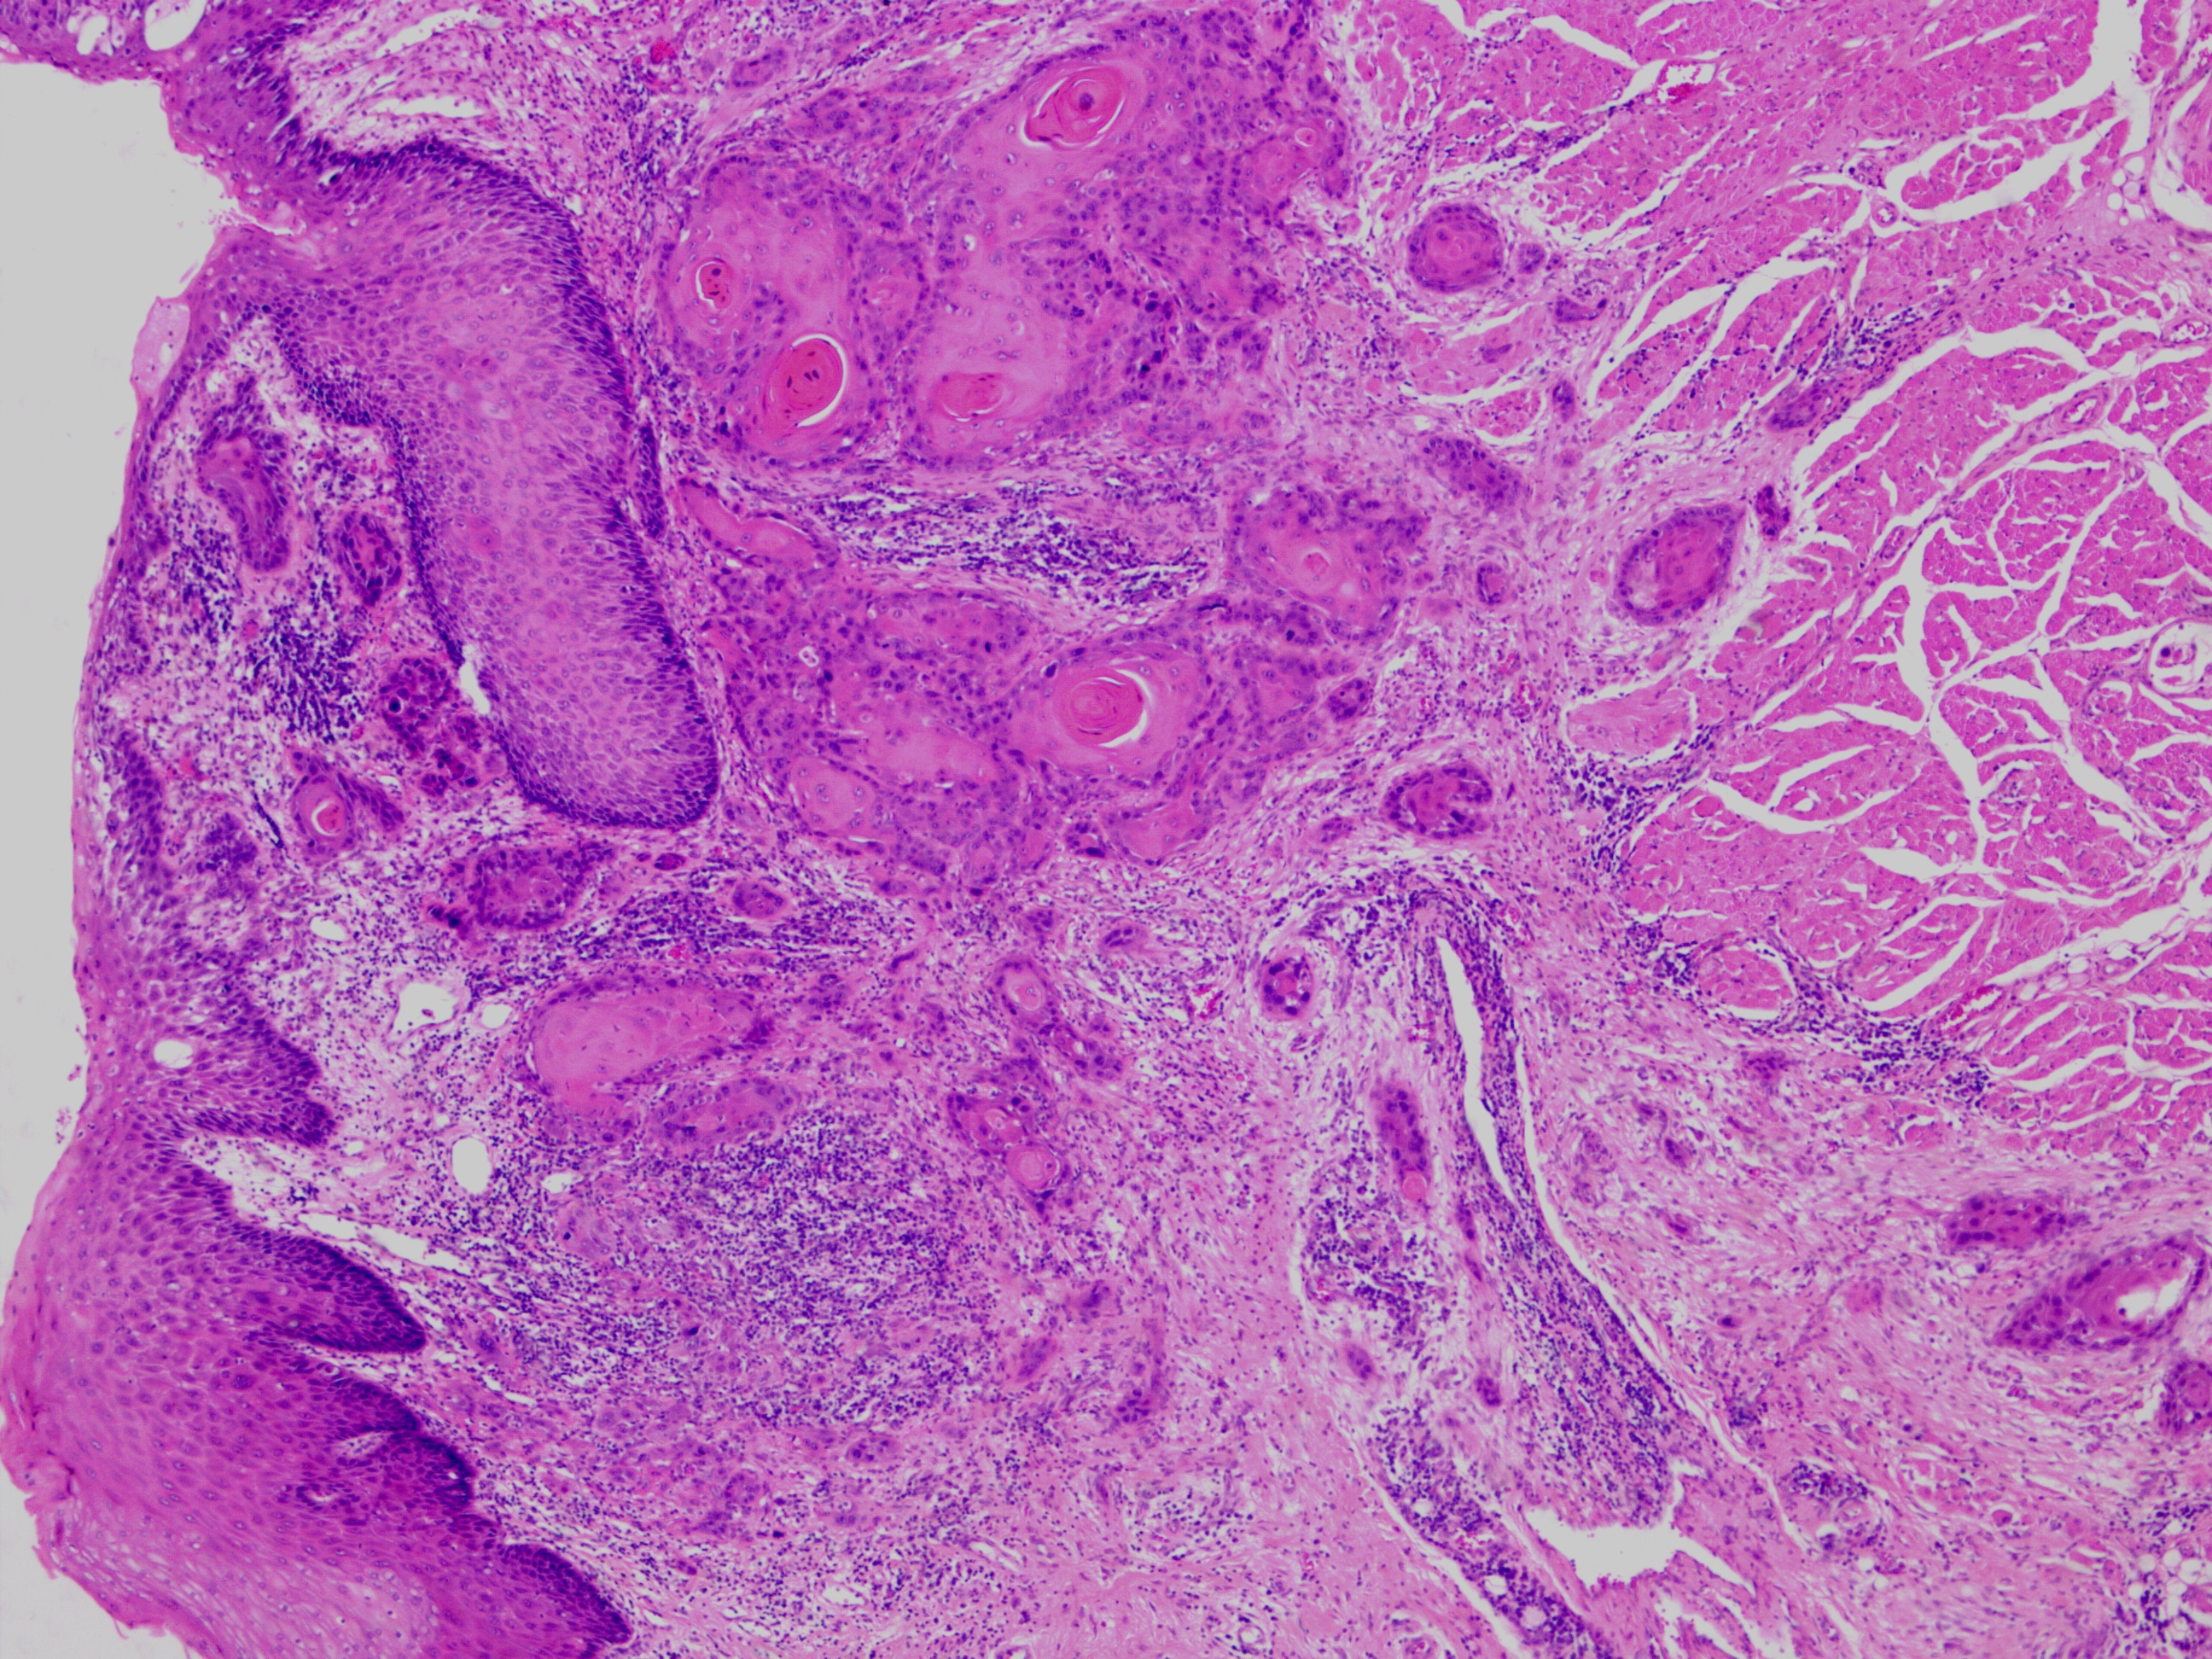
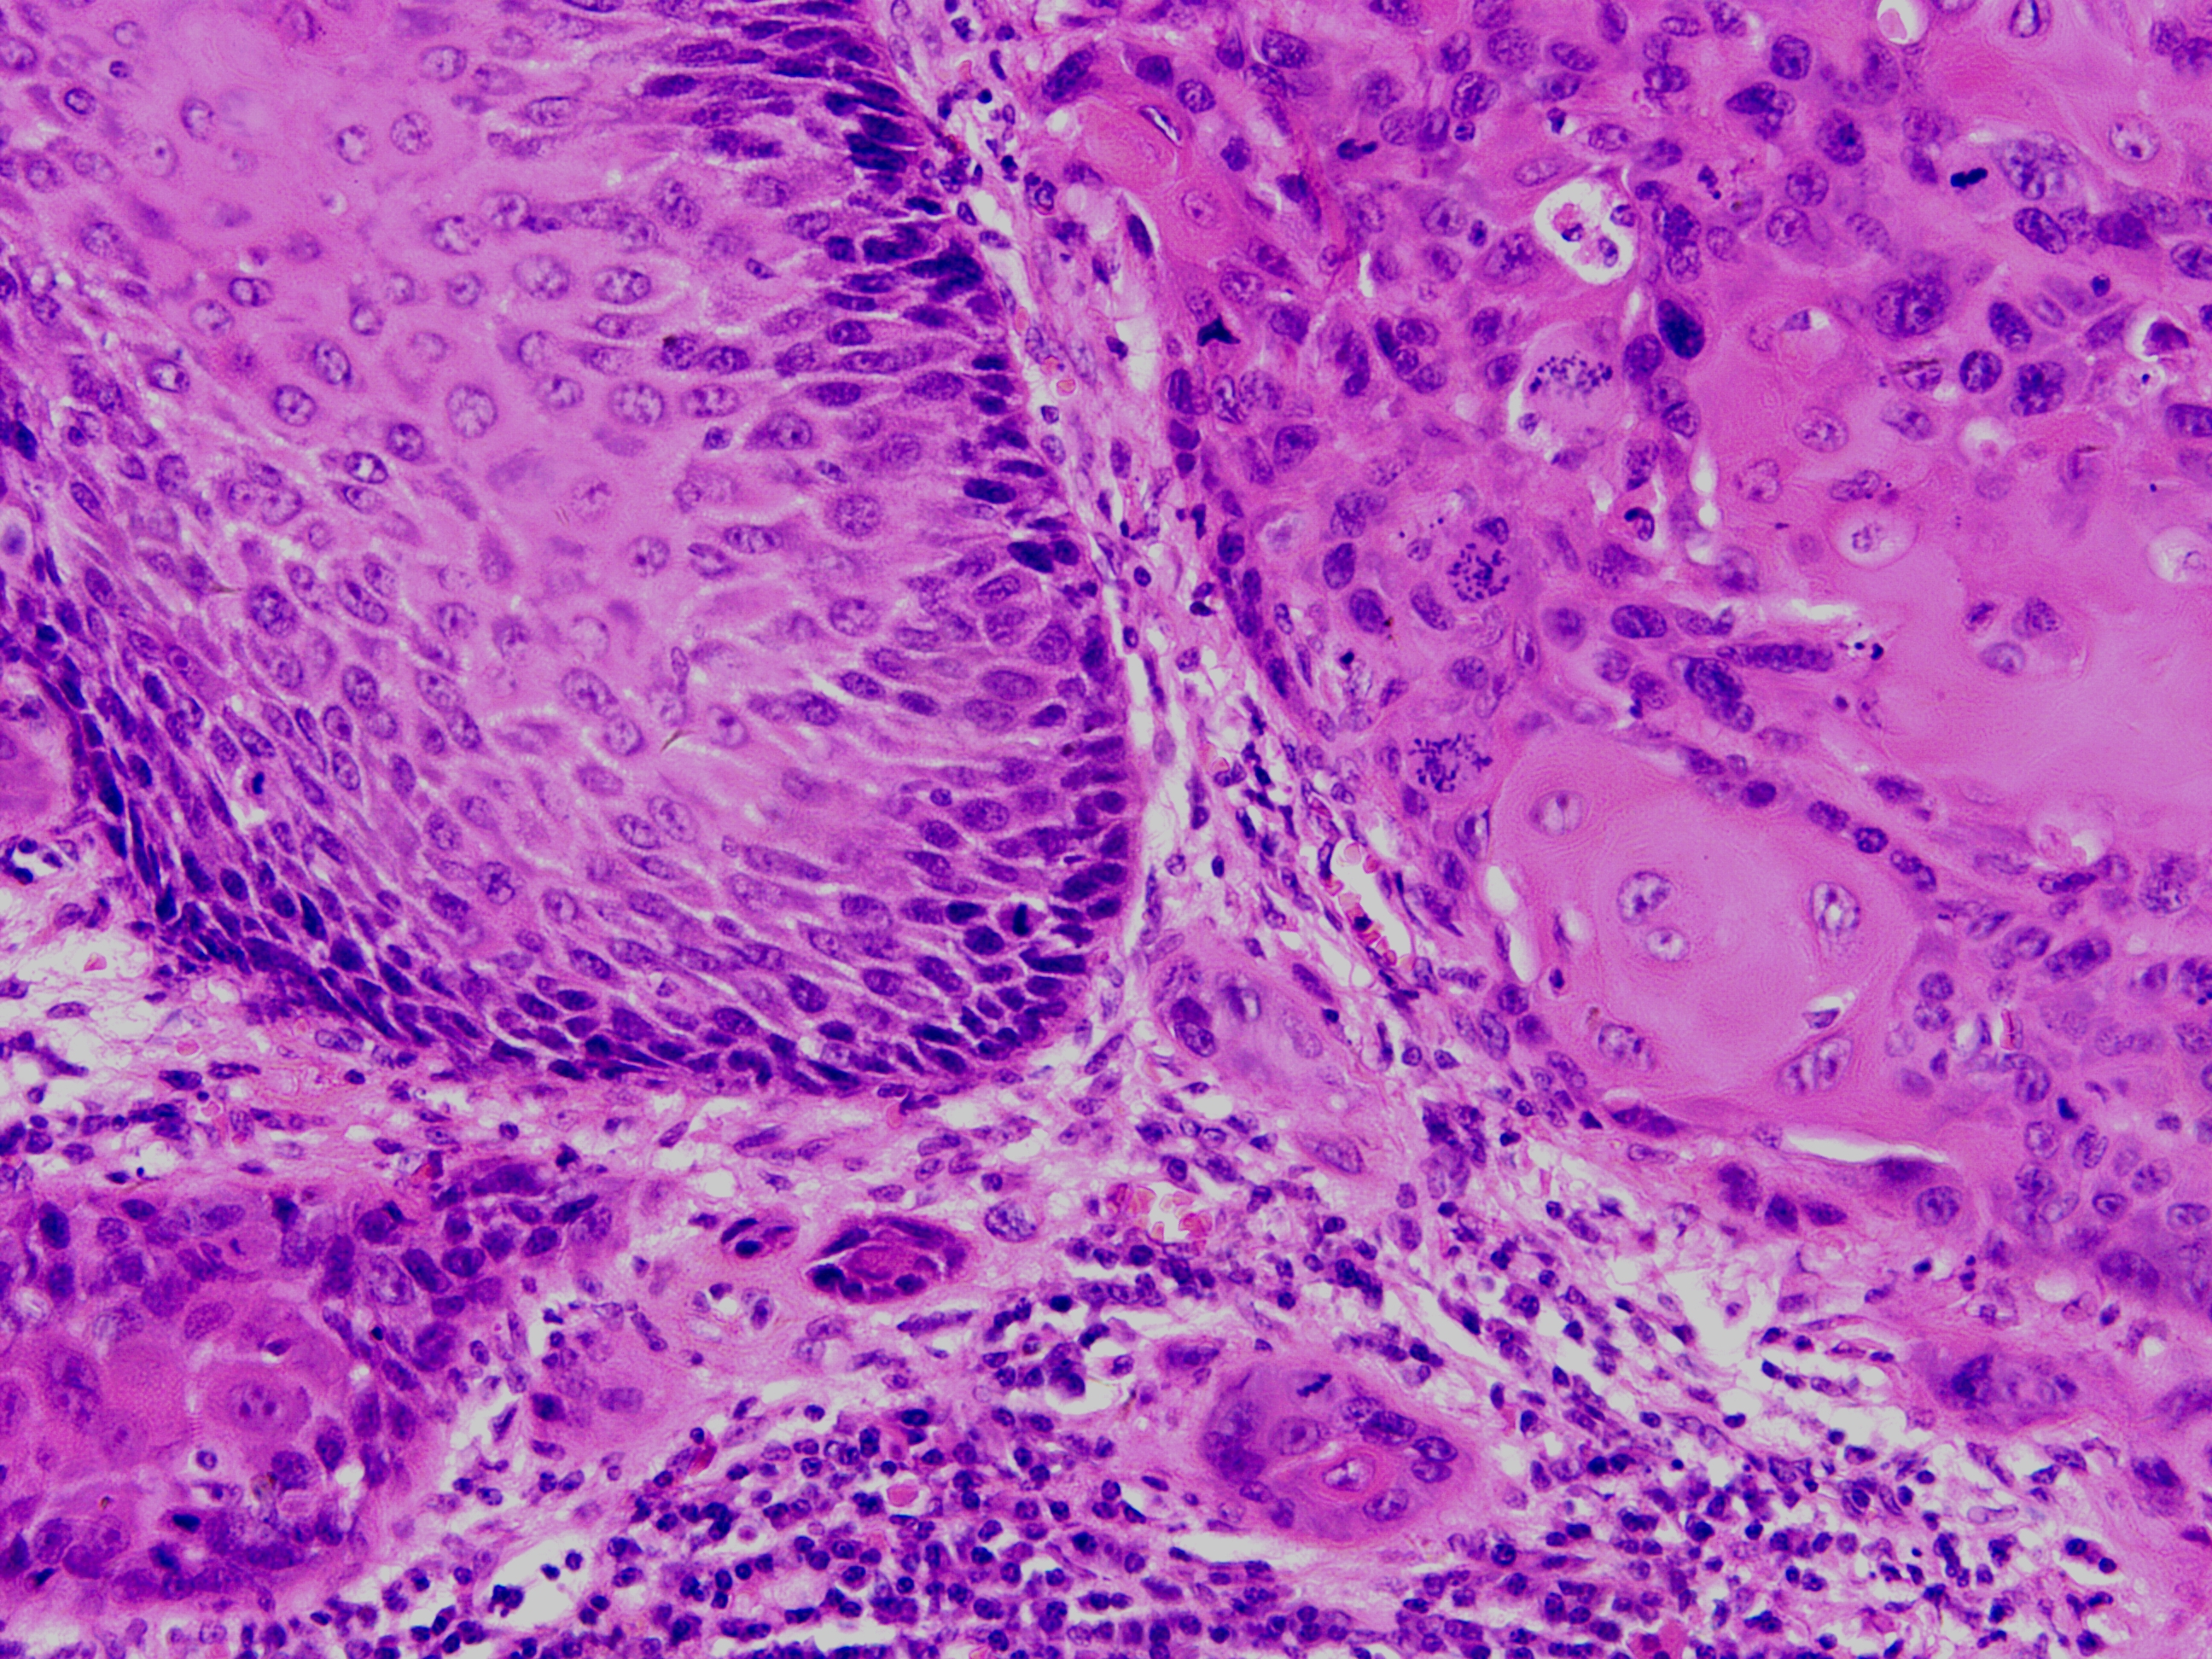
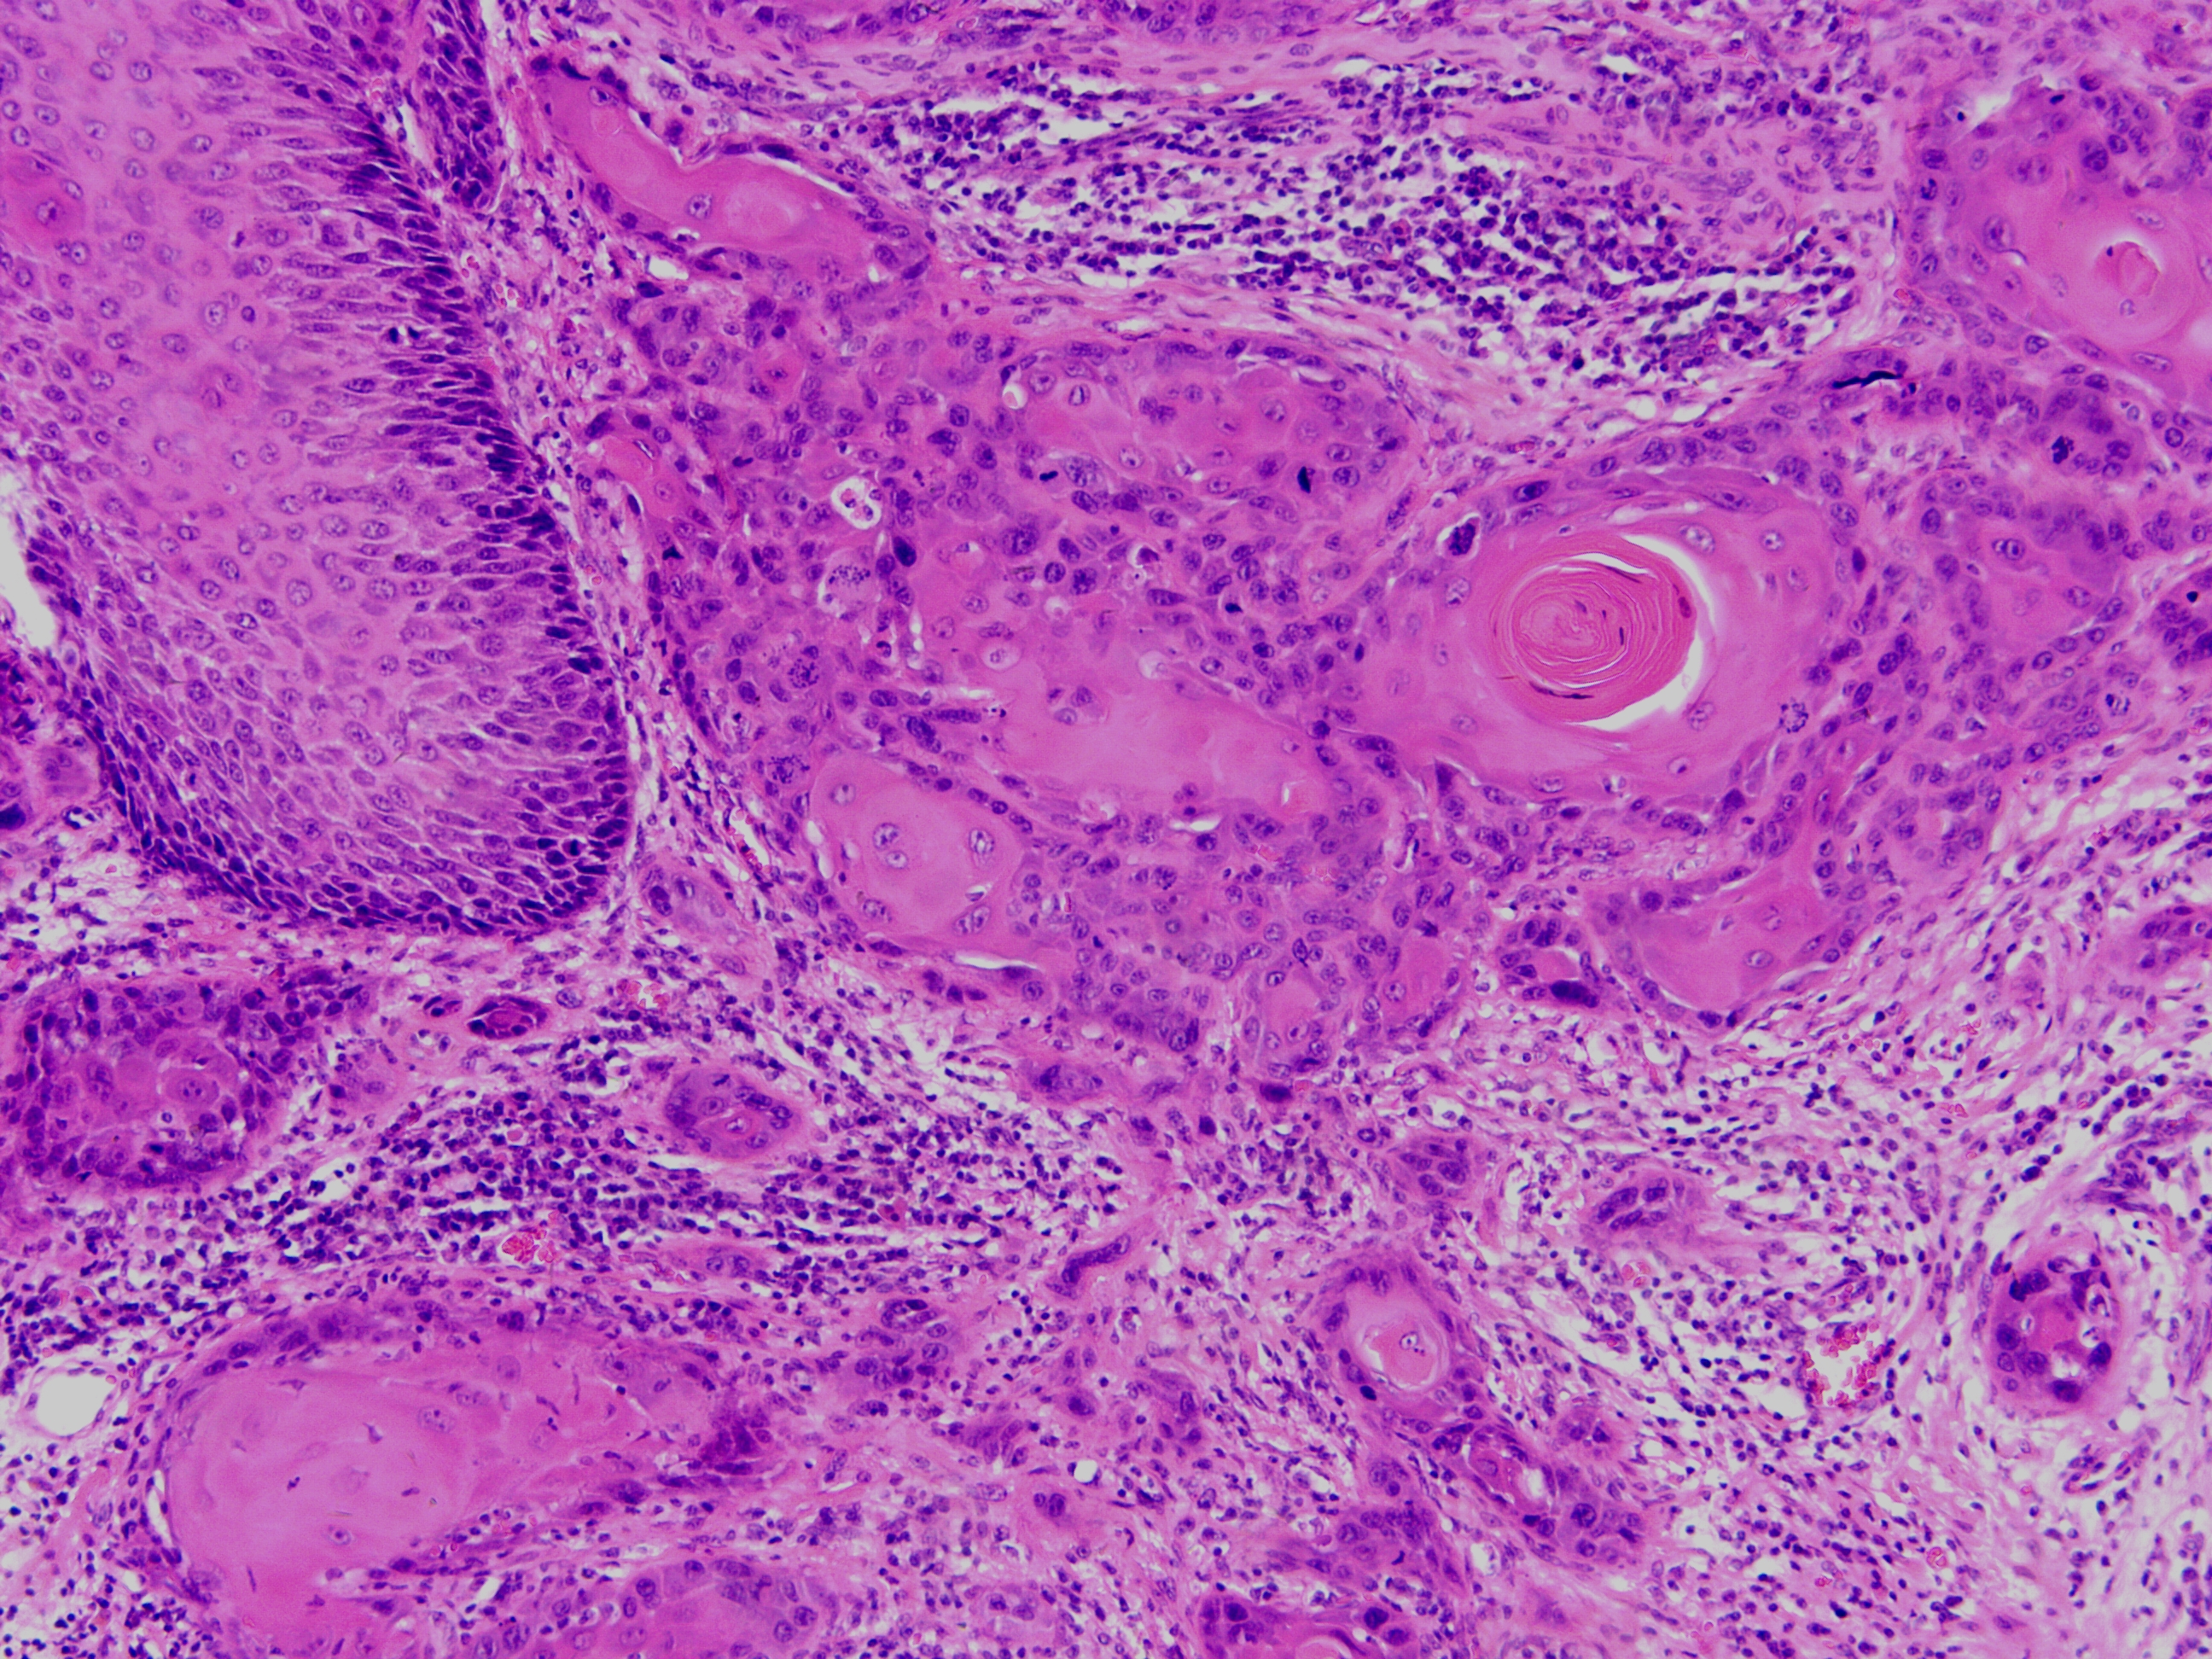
H&E-stained tissue from a patient who had surgery for a lesion of the tongue. The photos show the lesion using 4x, 20x and 10x objectives, in that order.
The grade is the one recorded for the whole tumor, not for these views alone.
Diagnosis: oral squamous cell carcinoma
Histologic grade: well differentiated